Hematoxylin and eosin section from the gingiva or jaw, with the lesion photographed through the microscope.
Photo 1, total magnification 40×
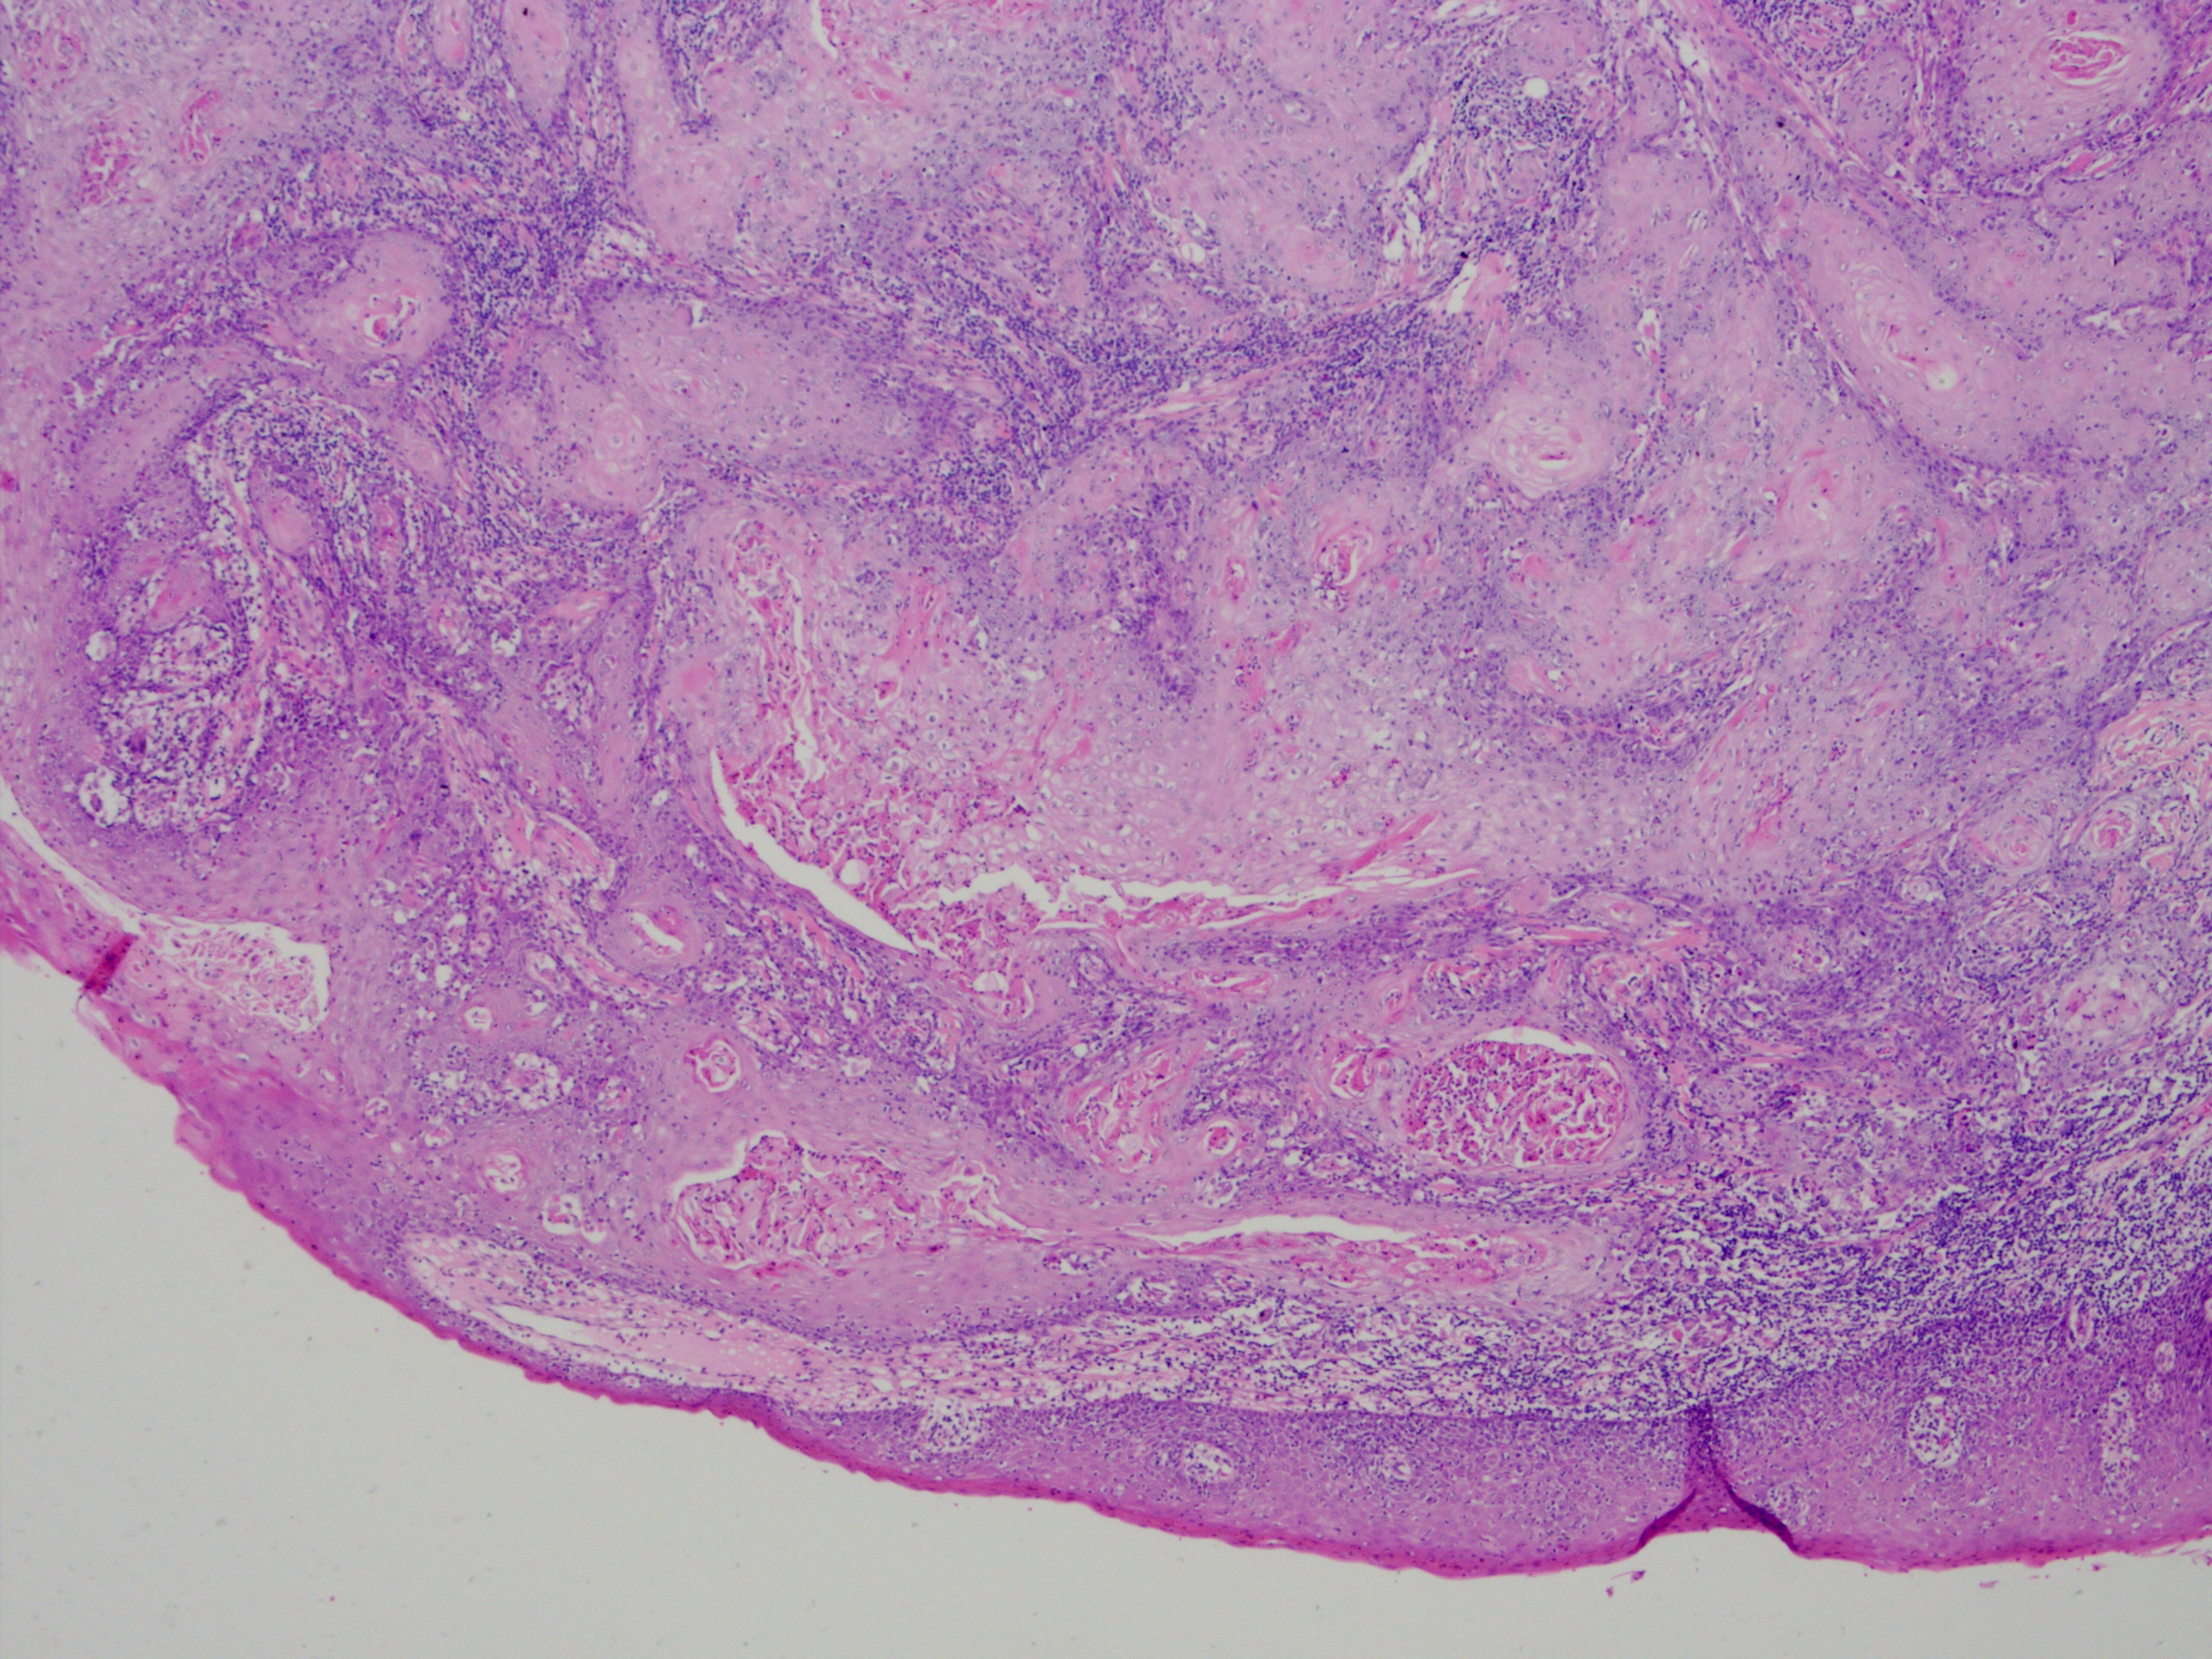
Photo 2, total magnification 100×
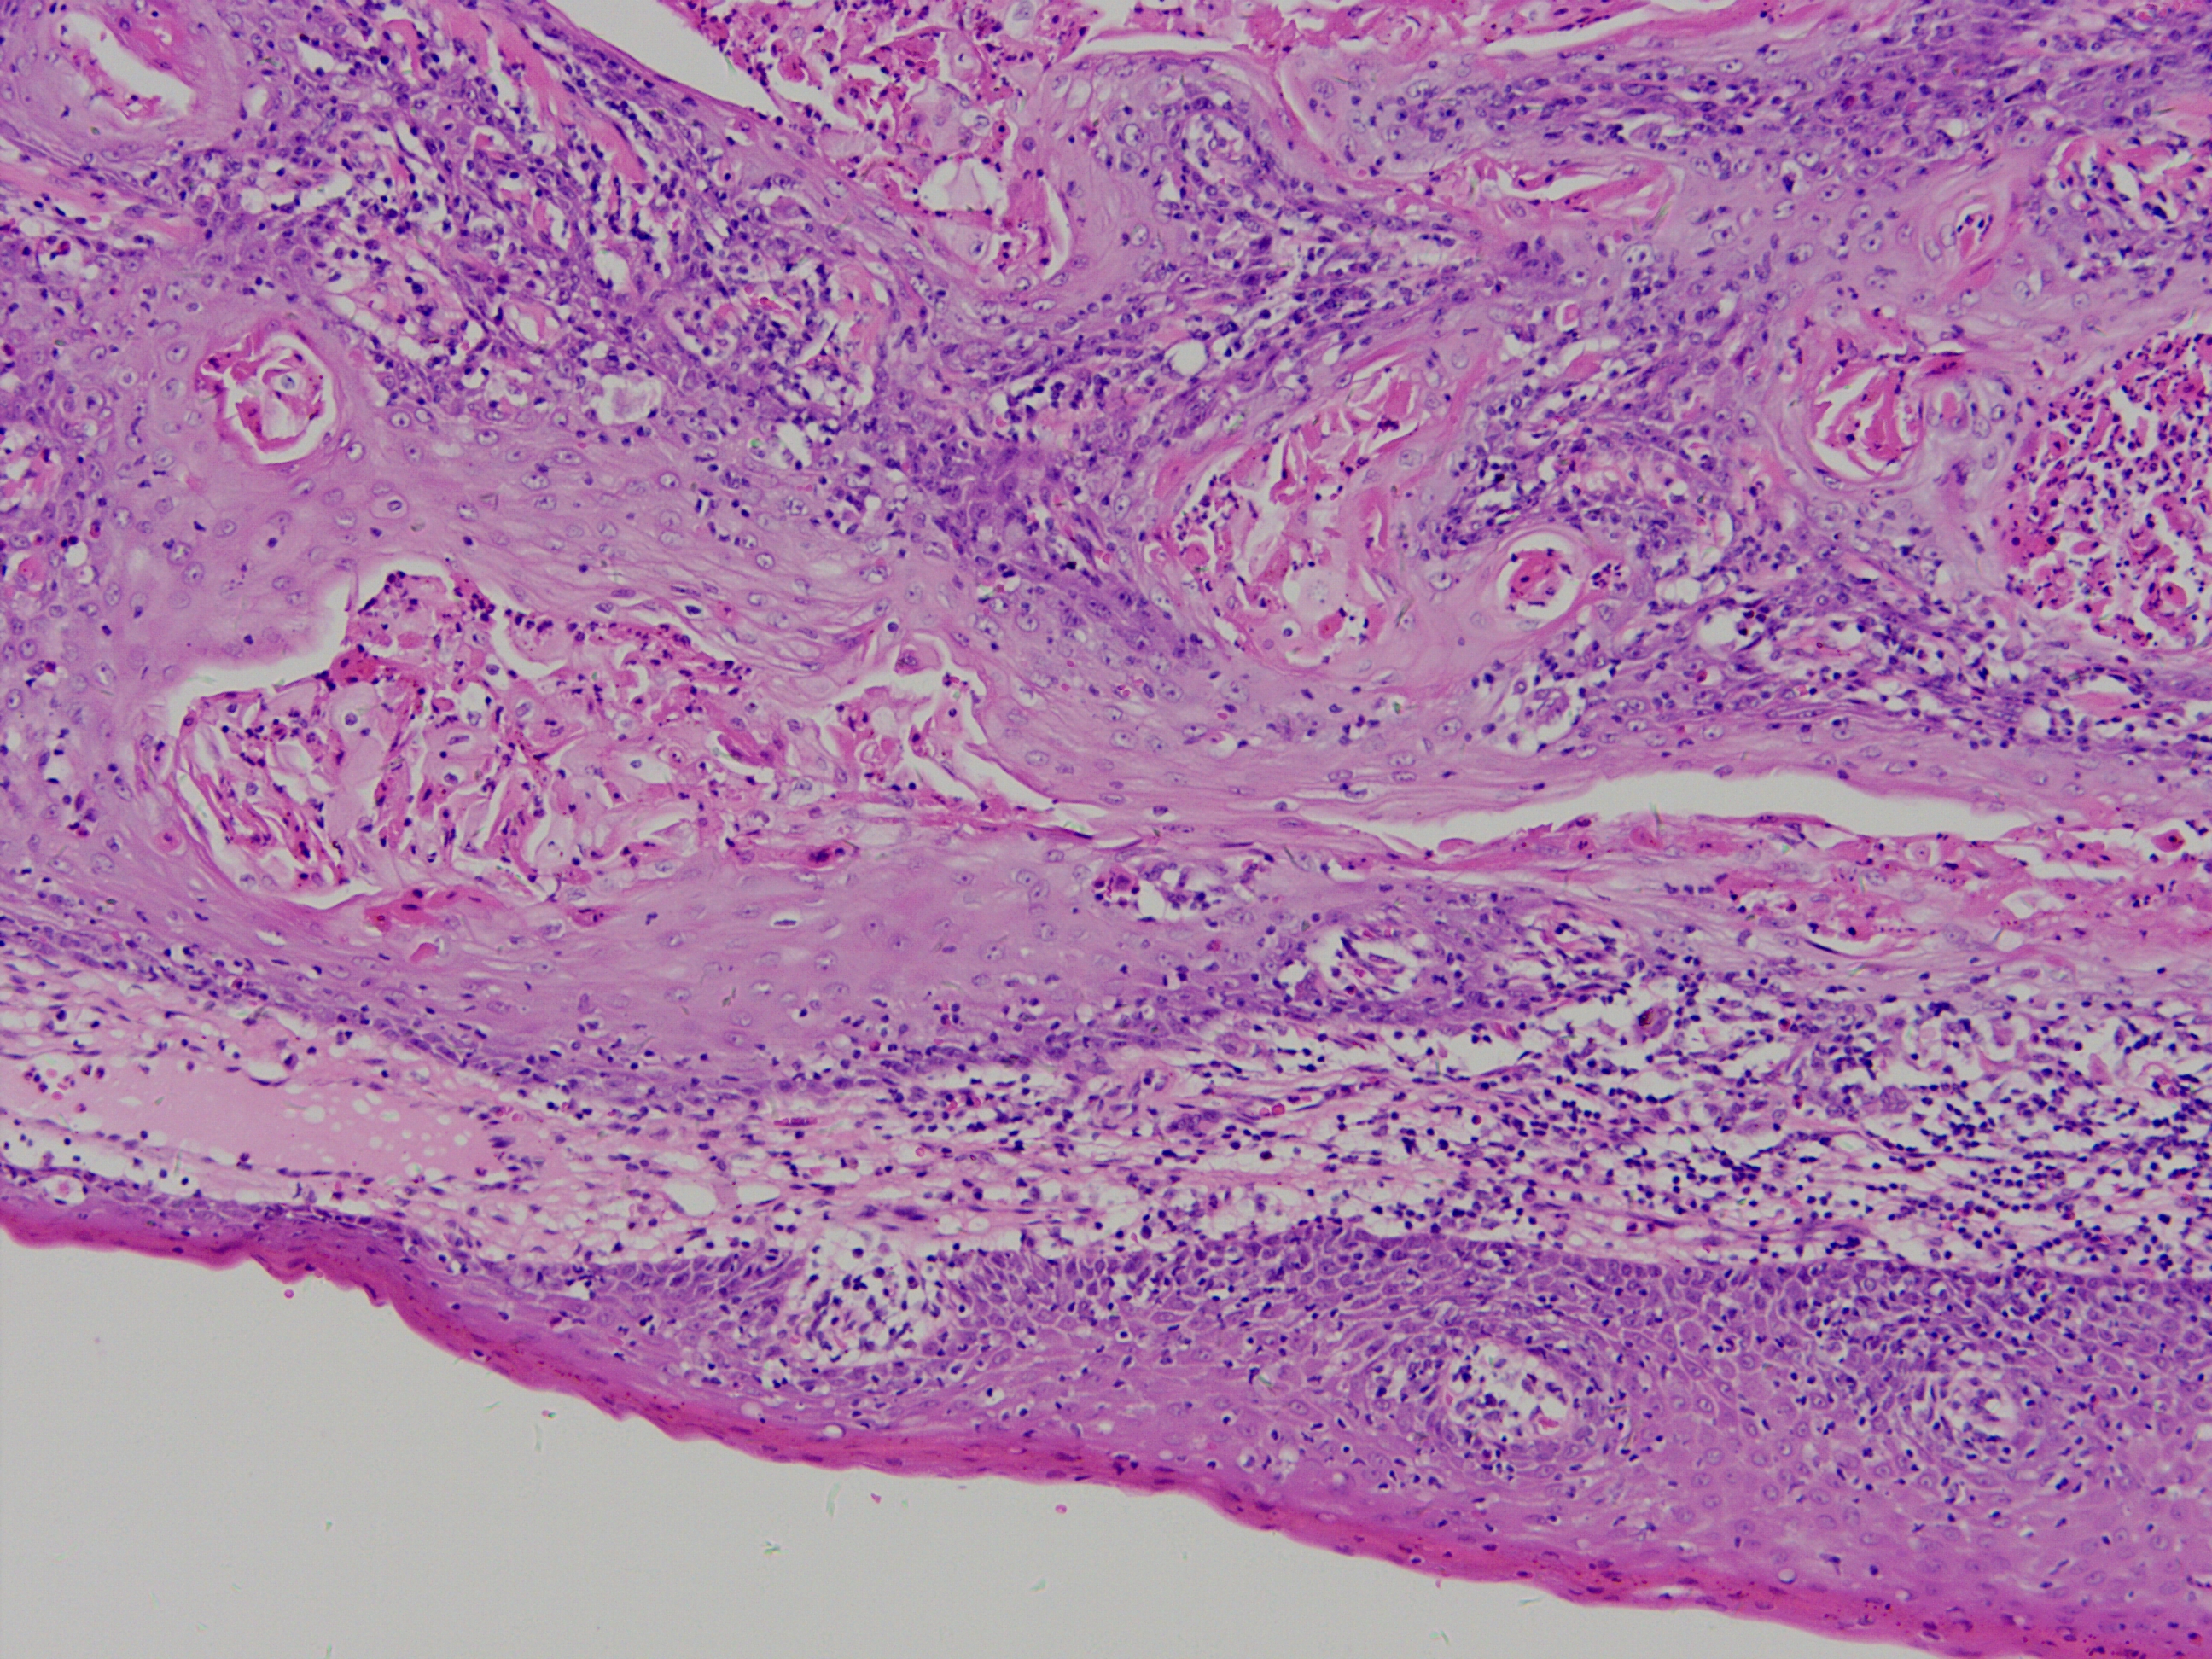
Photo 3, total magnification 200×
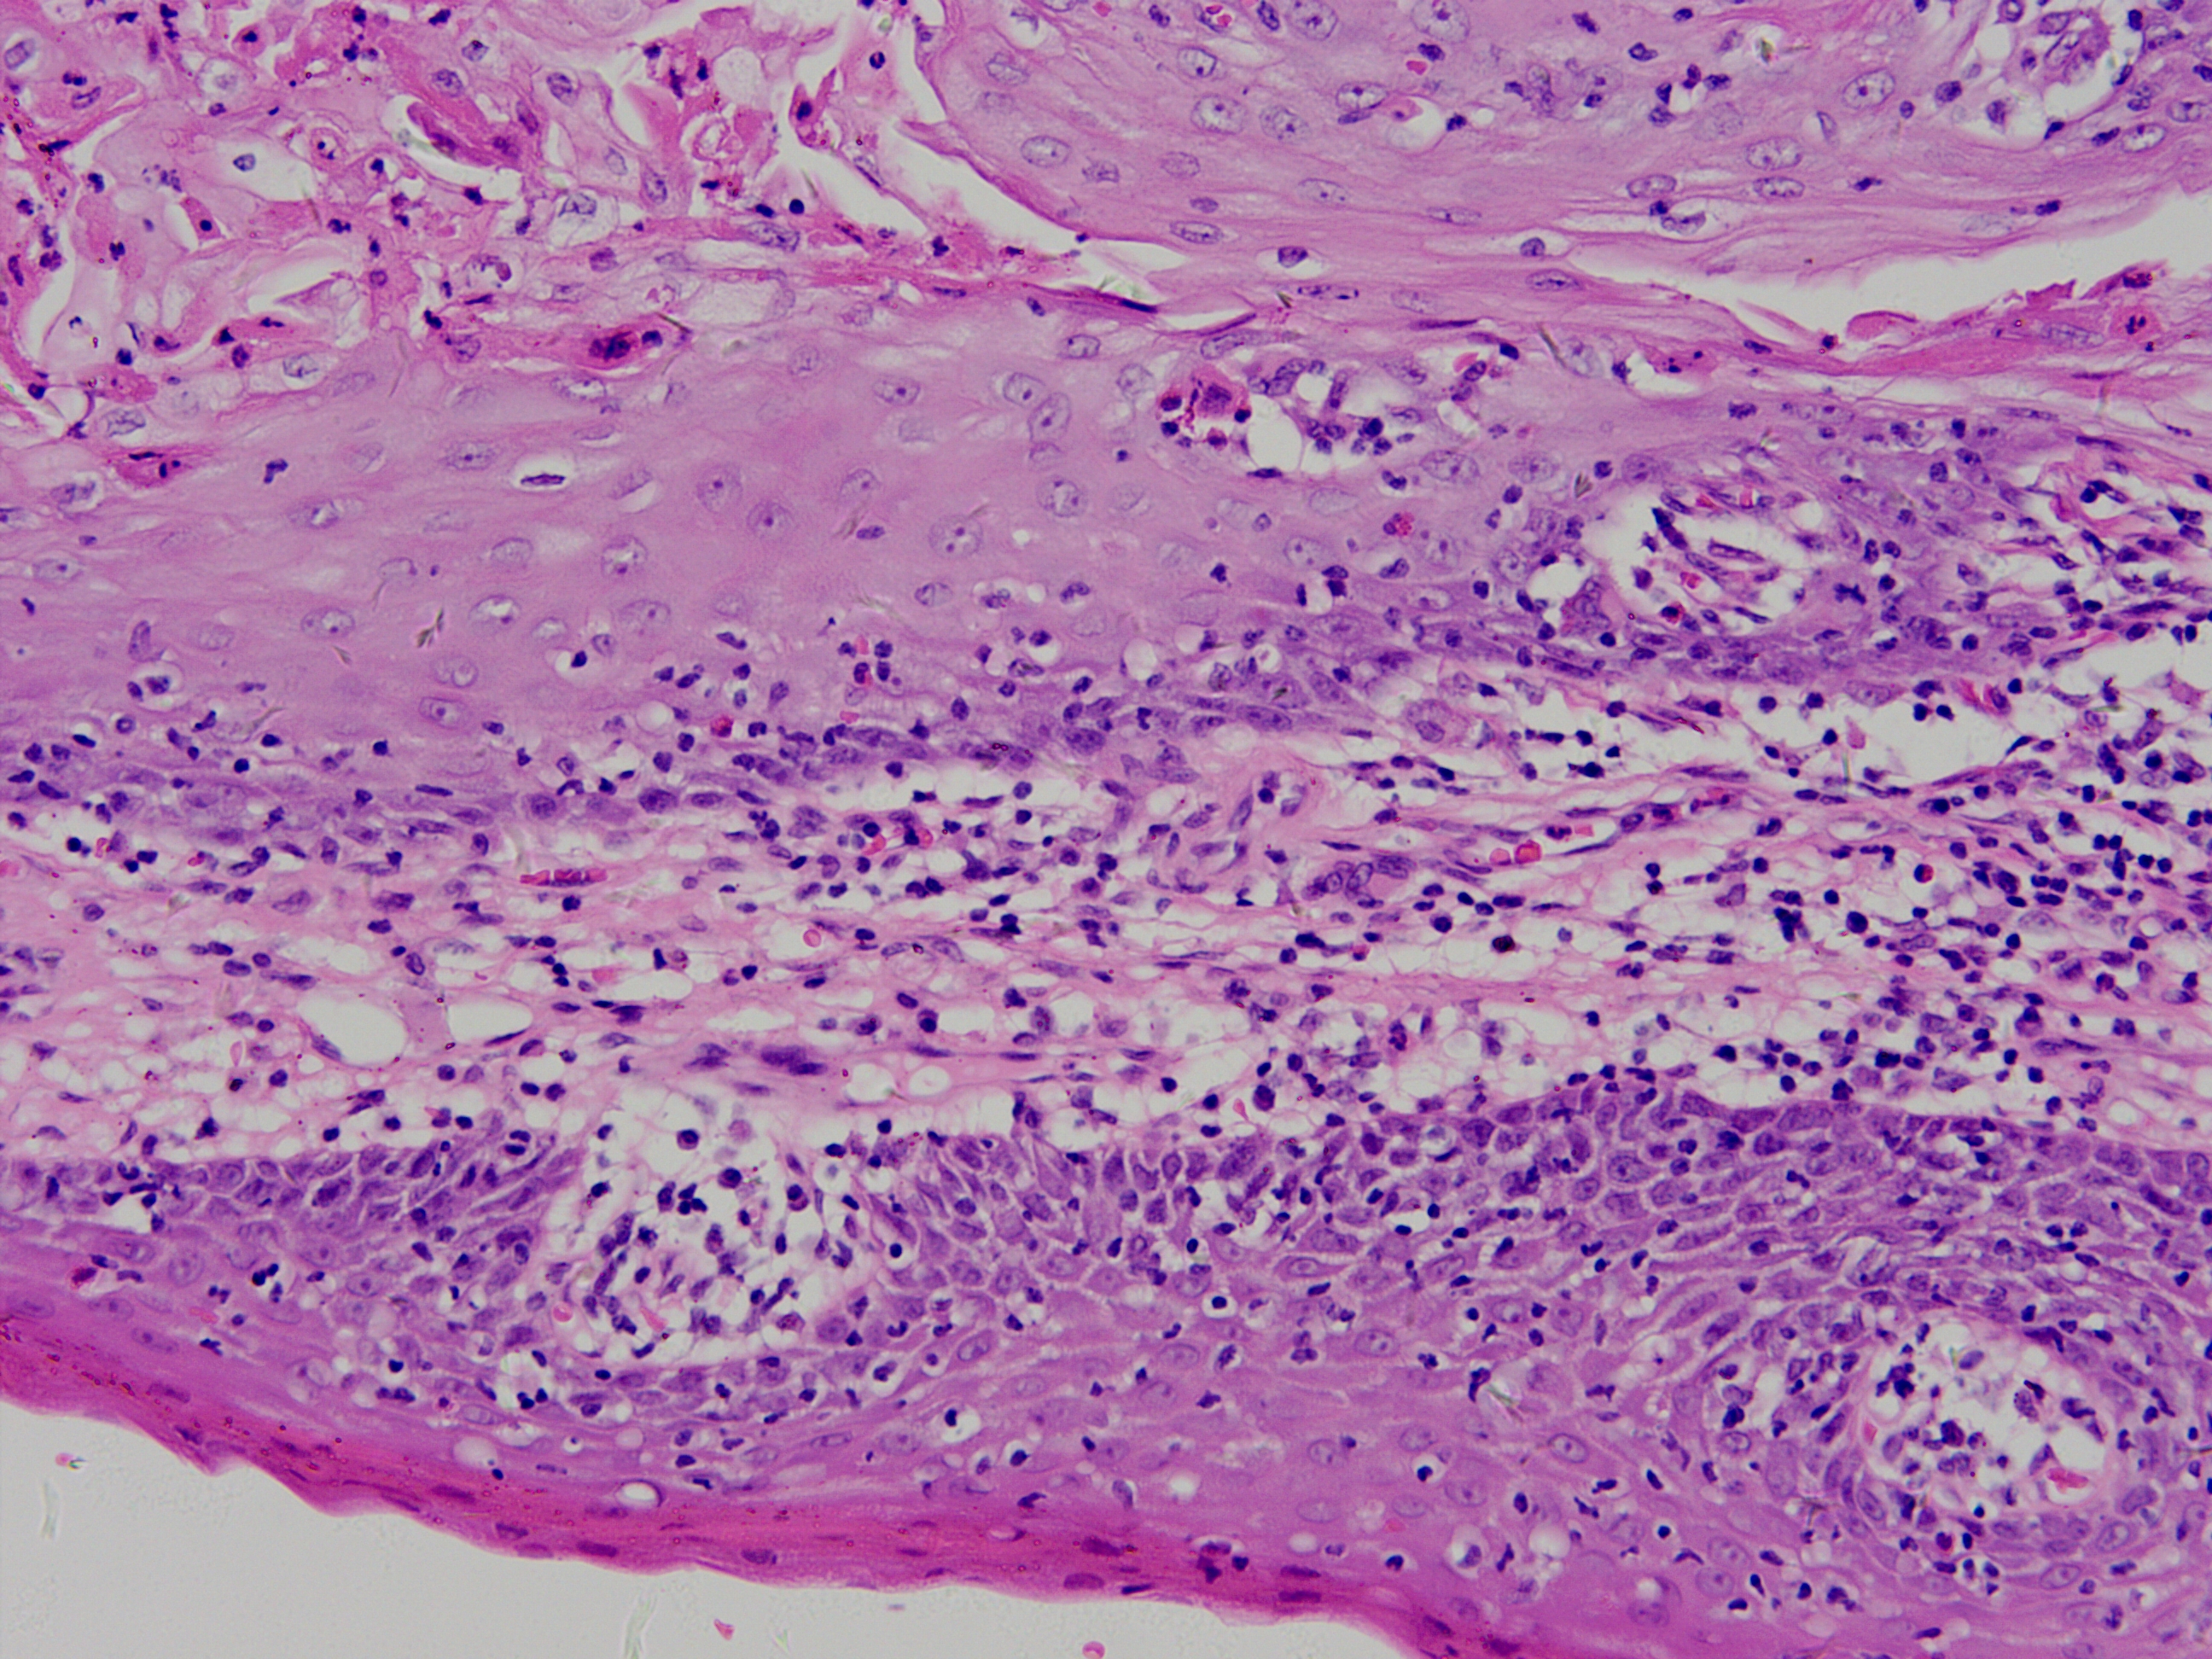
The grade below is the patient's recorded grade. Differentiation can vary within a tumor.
The tumor was diagnosed as moderately differentiated squamous cell carcinoma (G2).